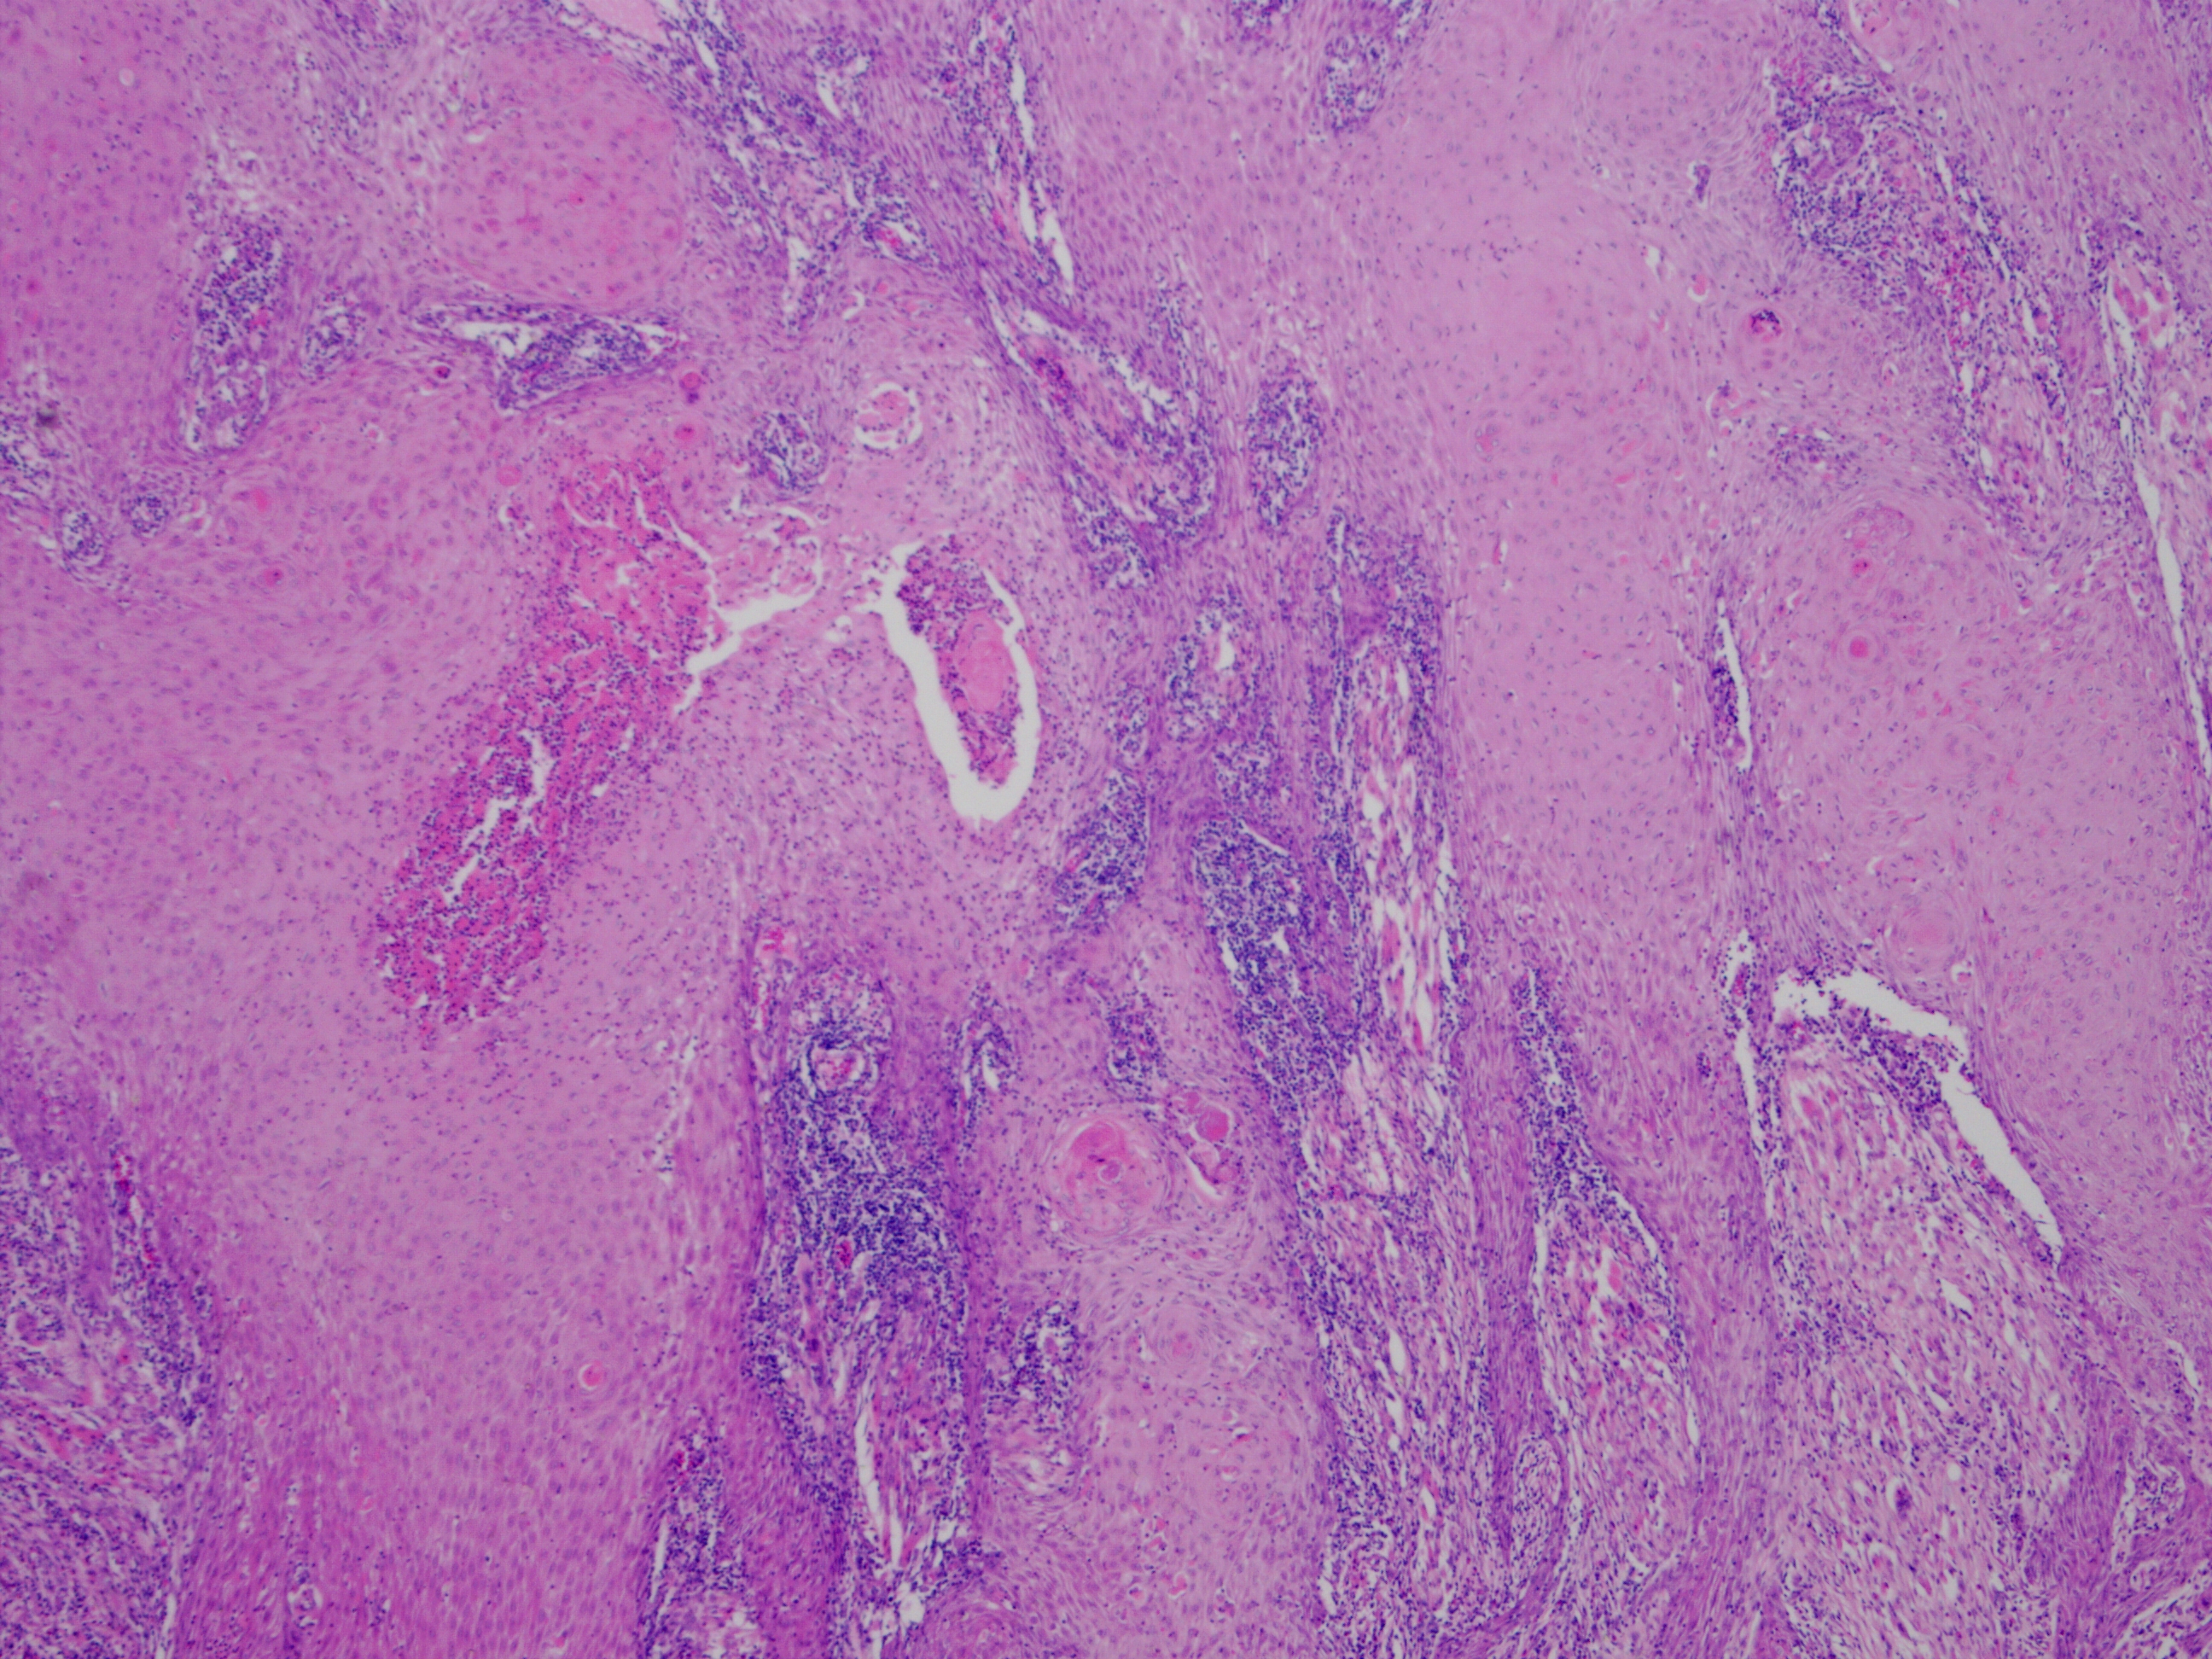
Image 1: H&E stain, ×40.
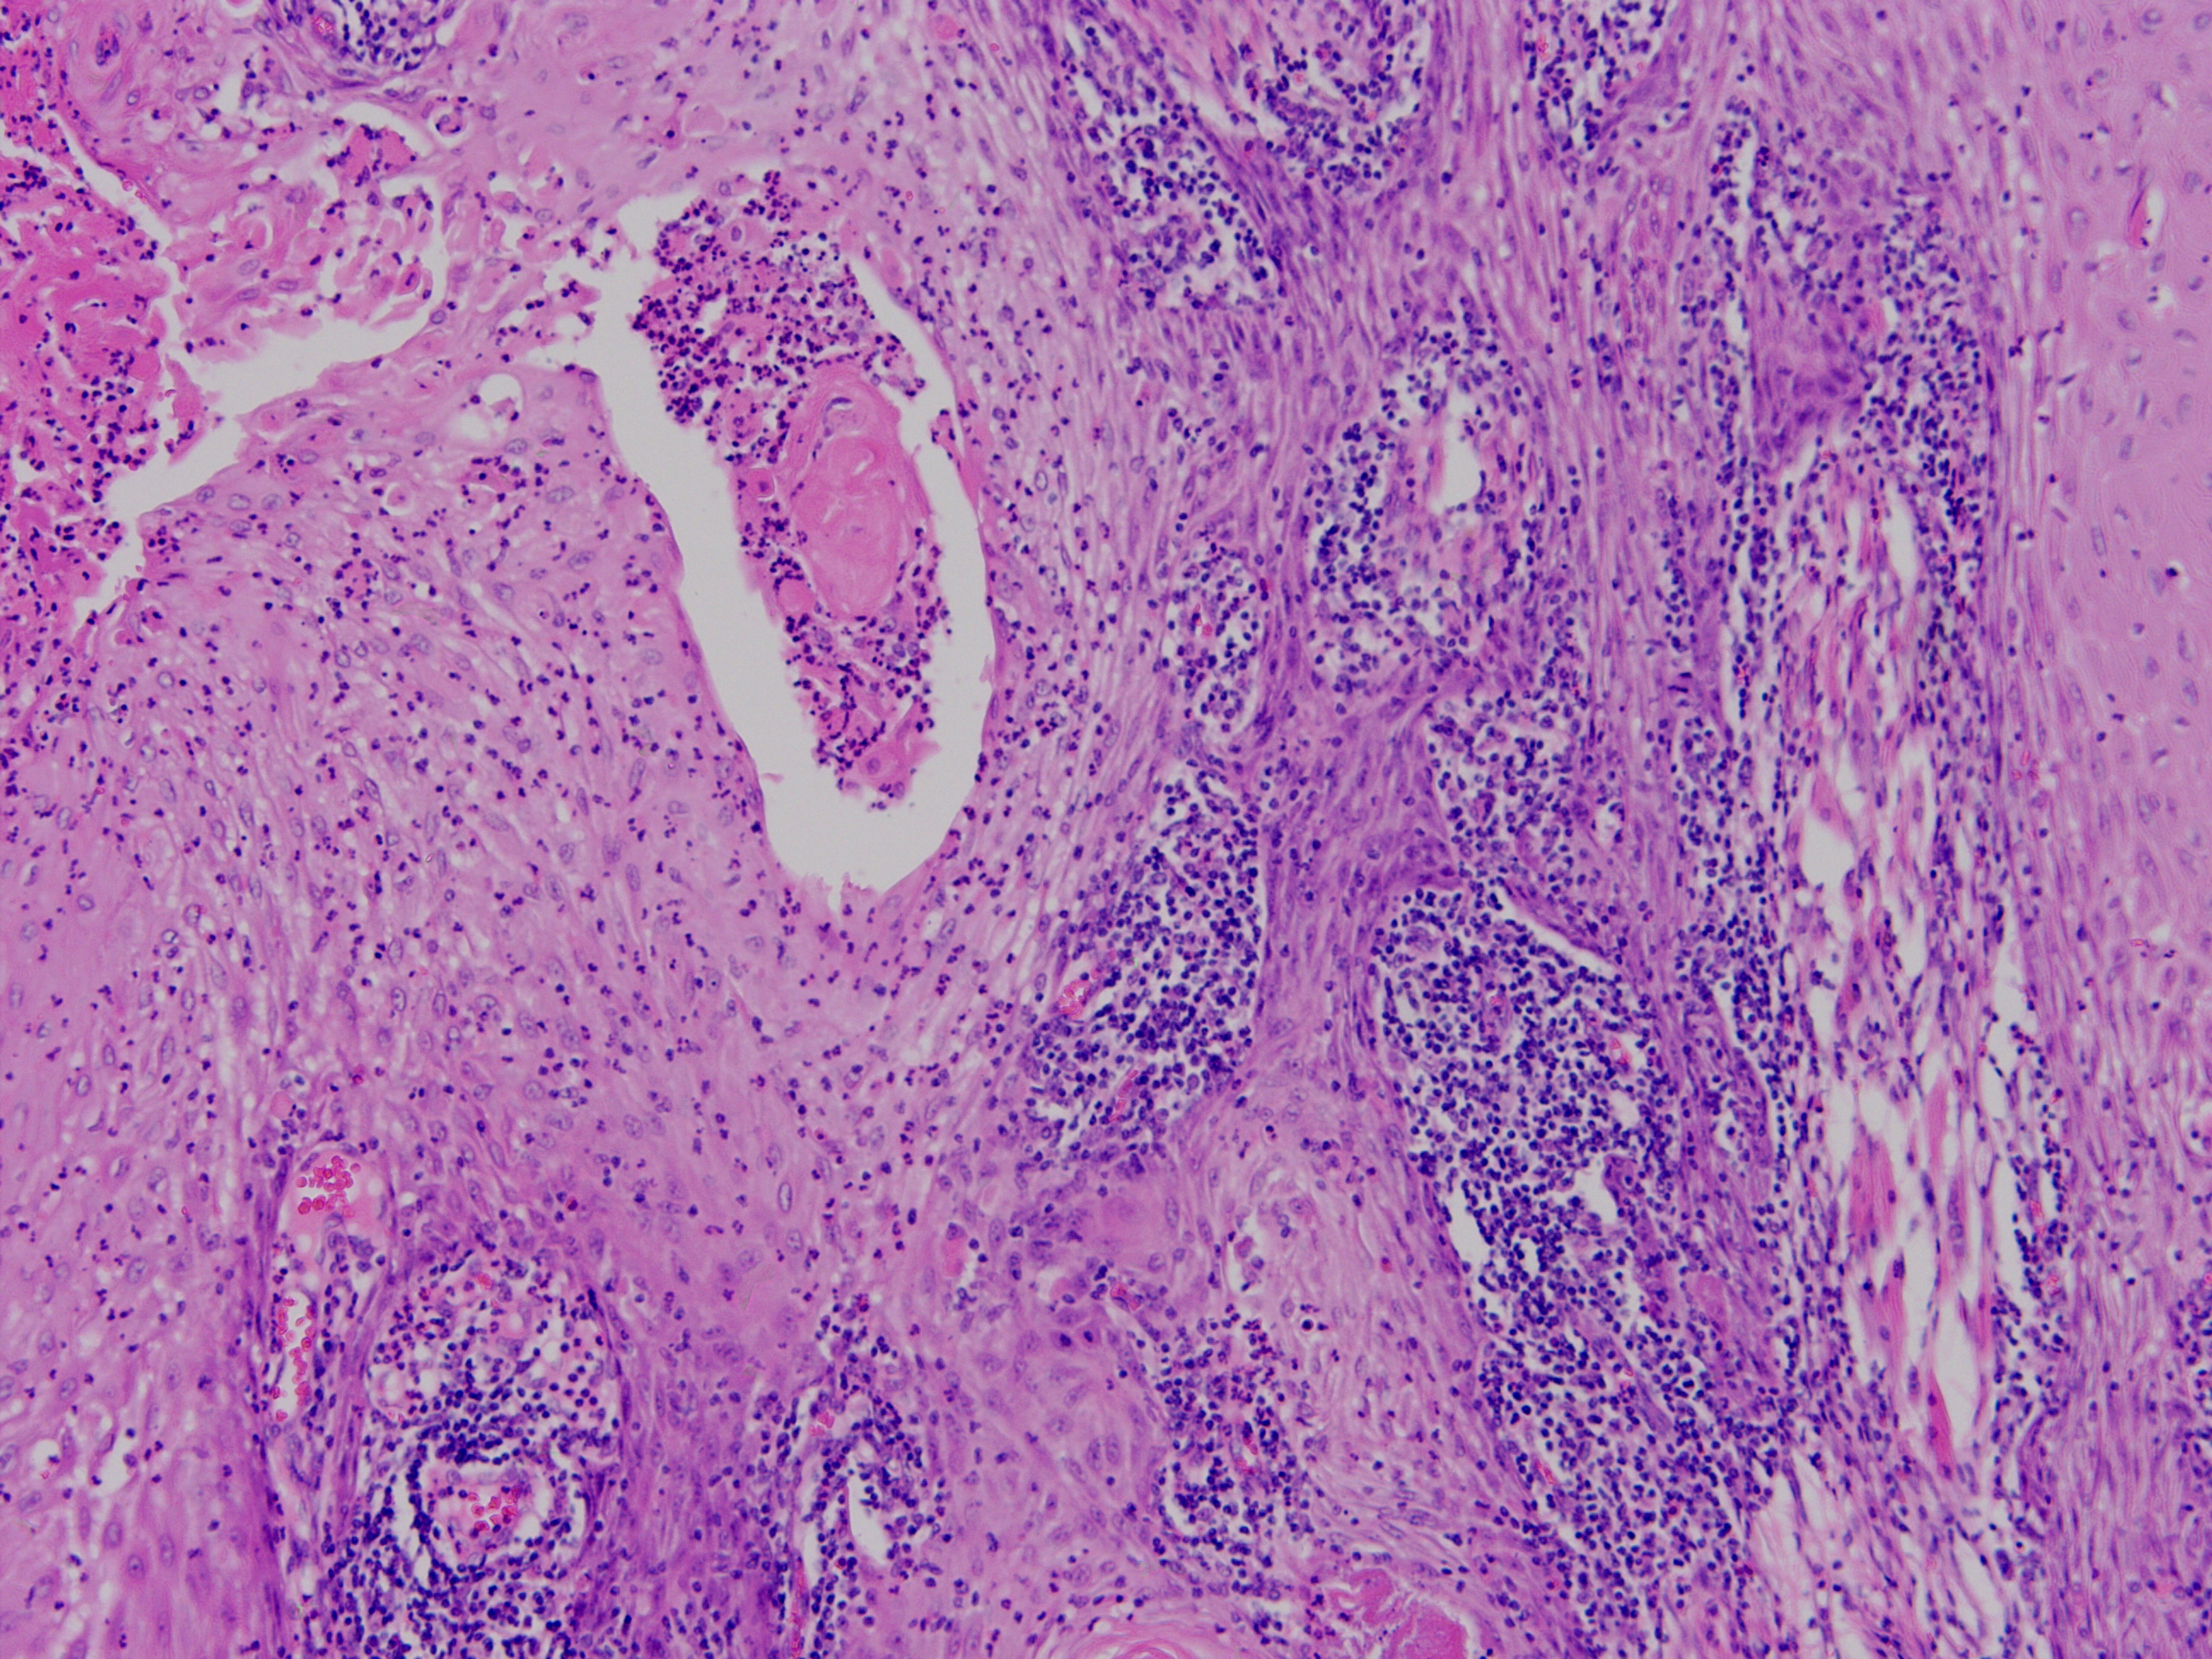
Image 2: H&E stain, ×100.
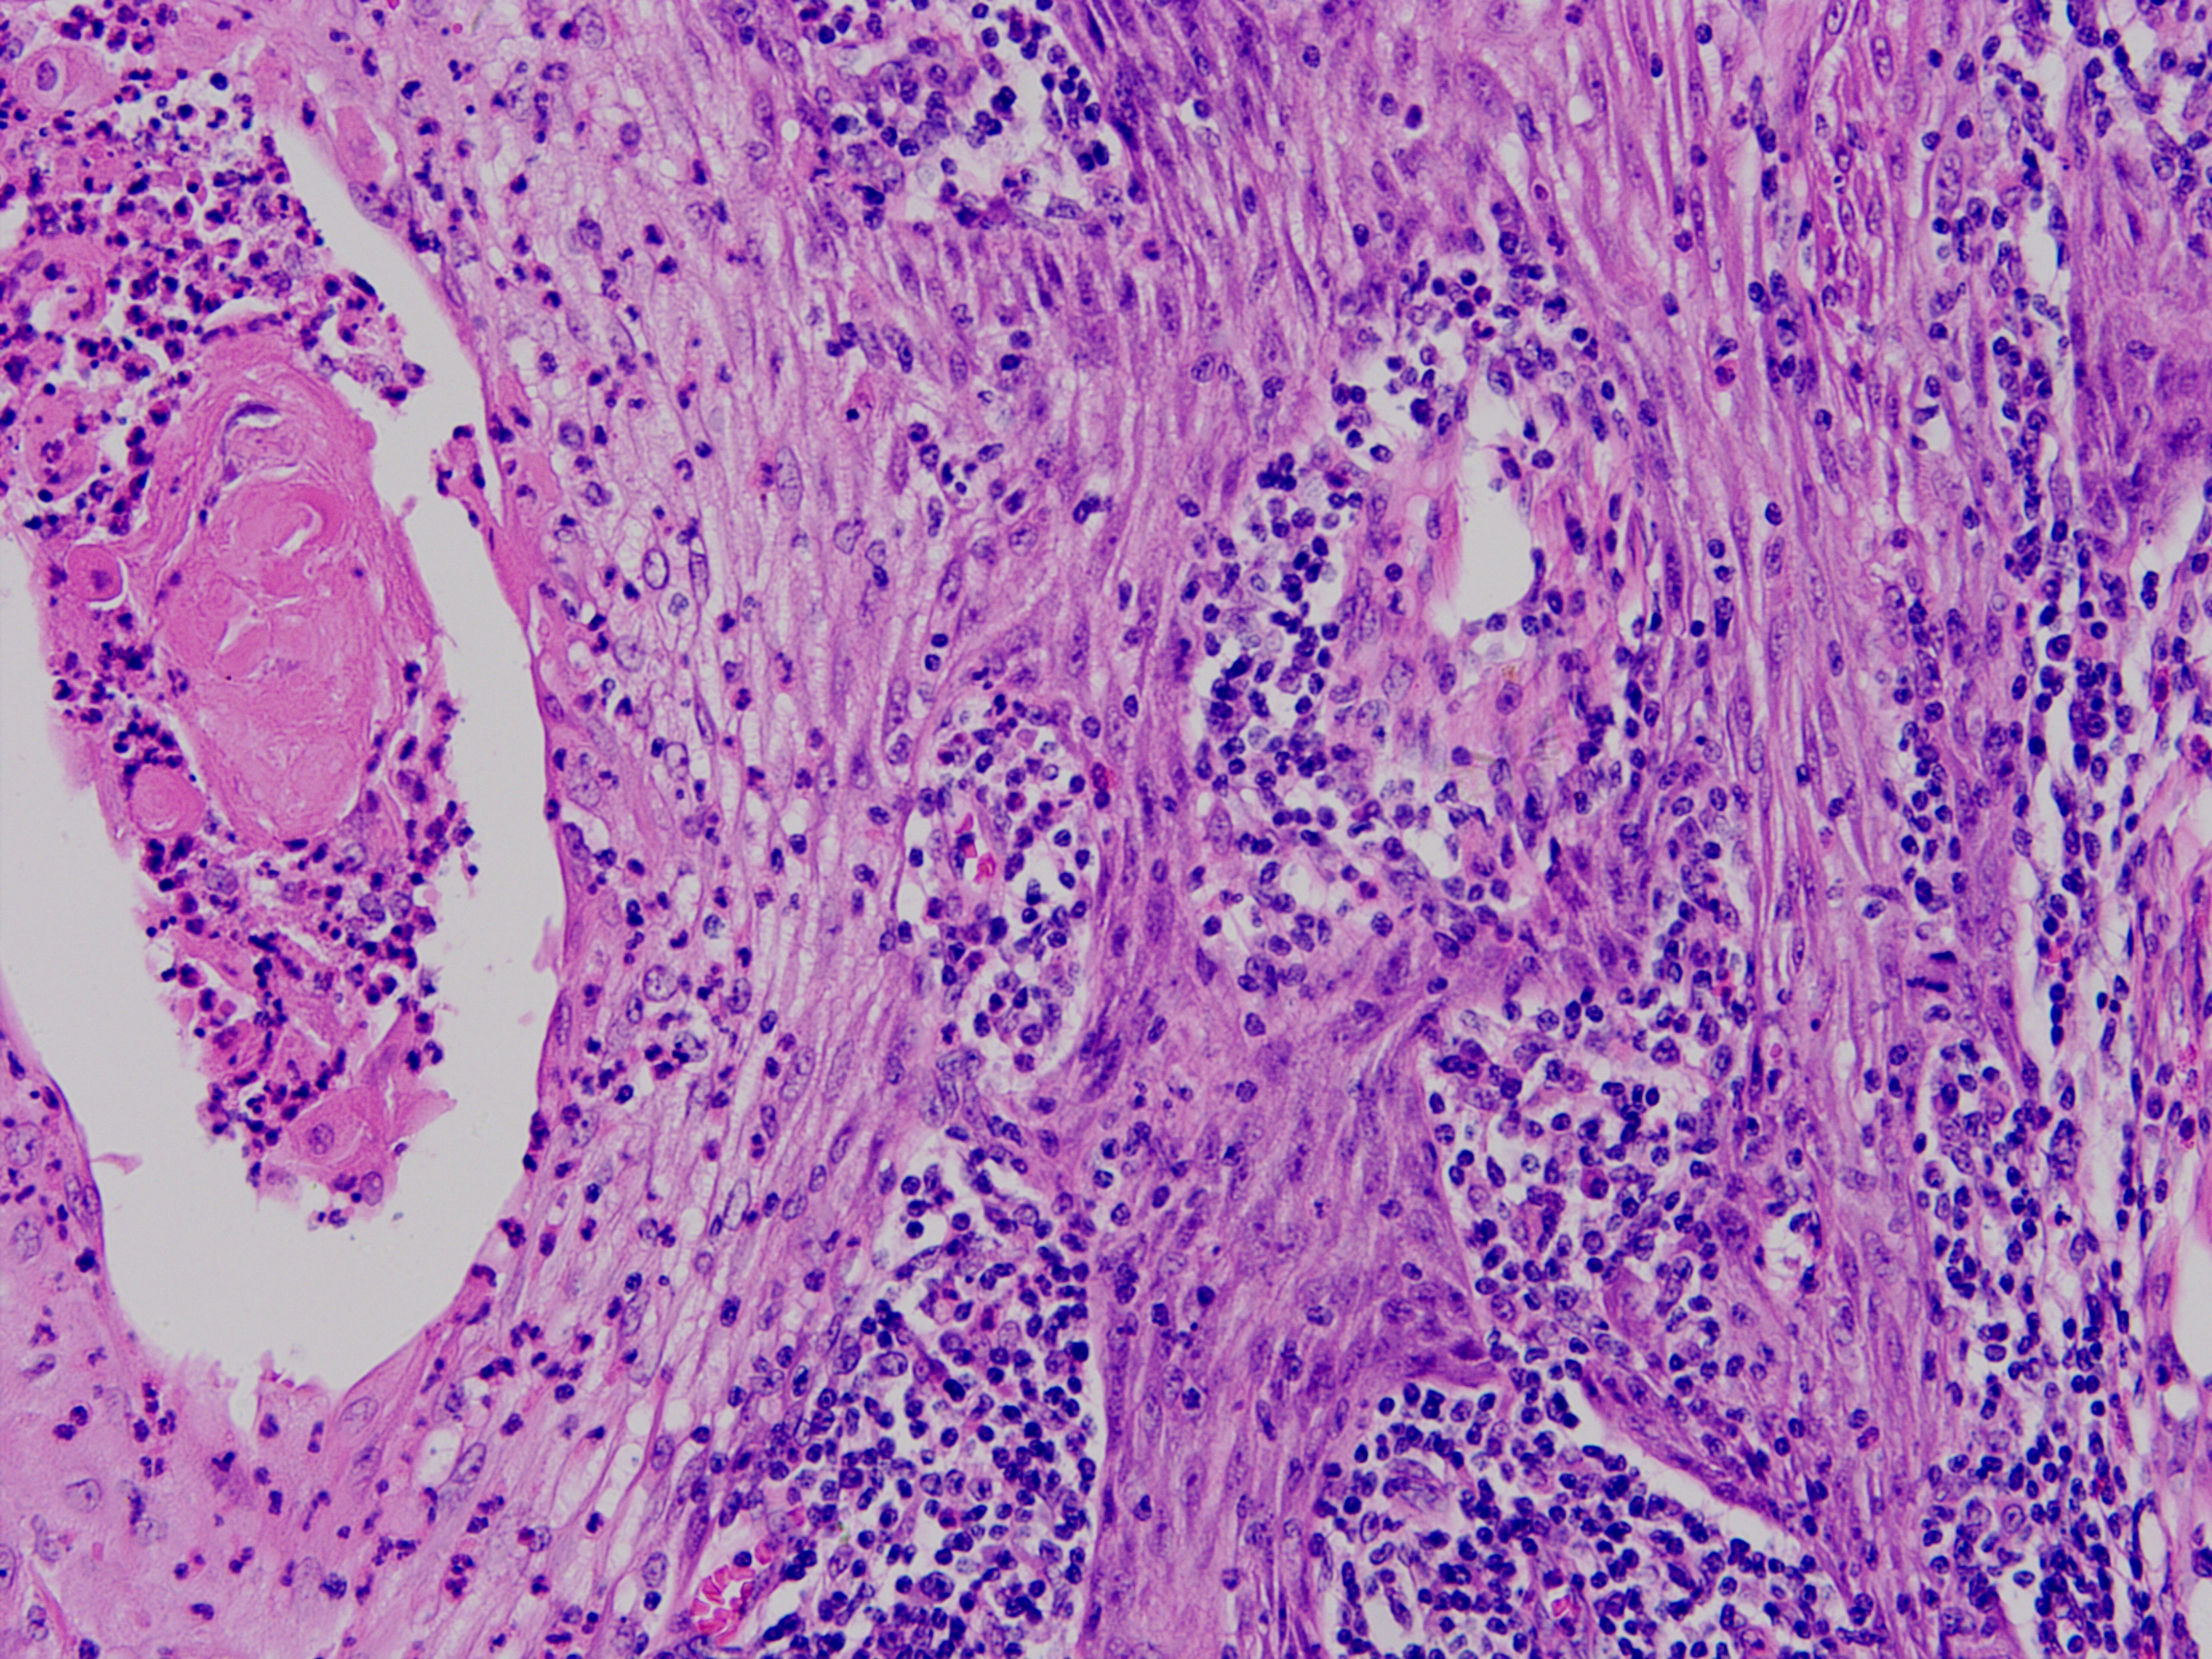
Image 3: H&E stain, ×200.
Three microscope photos: a lesion removed from the tongue, stained with H&E, showing the center of the lesion.
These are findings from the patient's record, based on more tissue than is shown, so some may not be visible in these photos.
The patient's tumor was reported as well differentiated squamous cell carcinoma of the tongue. There is no record of perineural invasion, intravascular tumor emboli or lymph node metastasis. The surgical margin was recorded as clear of tumor.